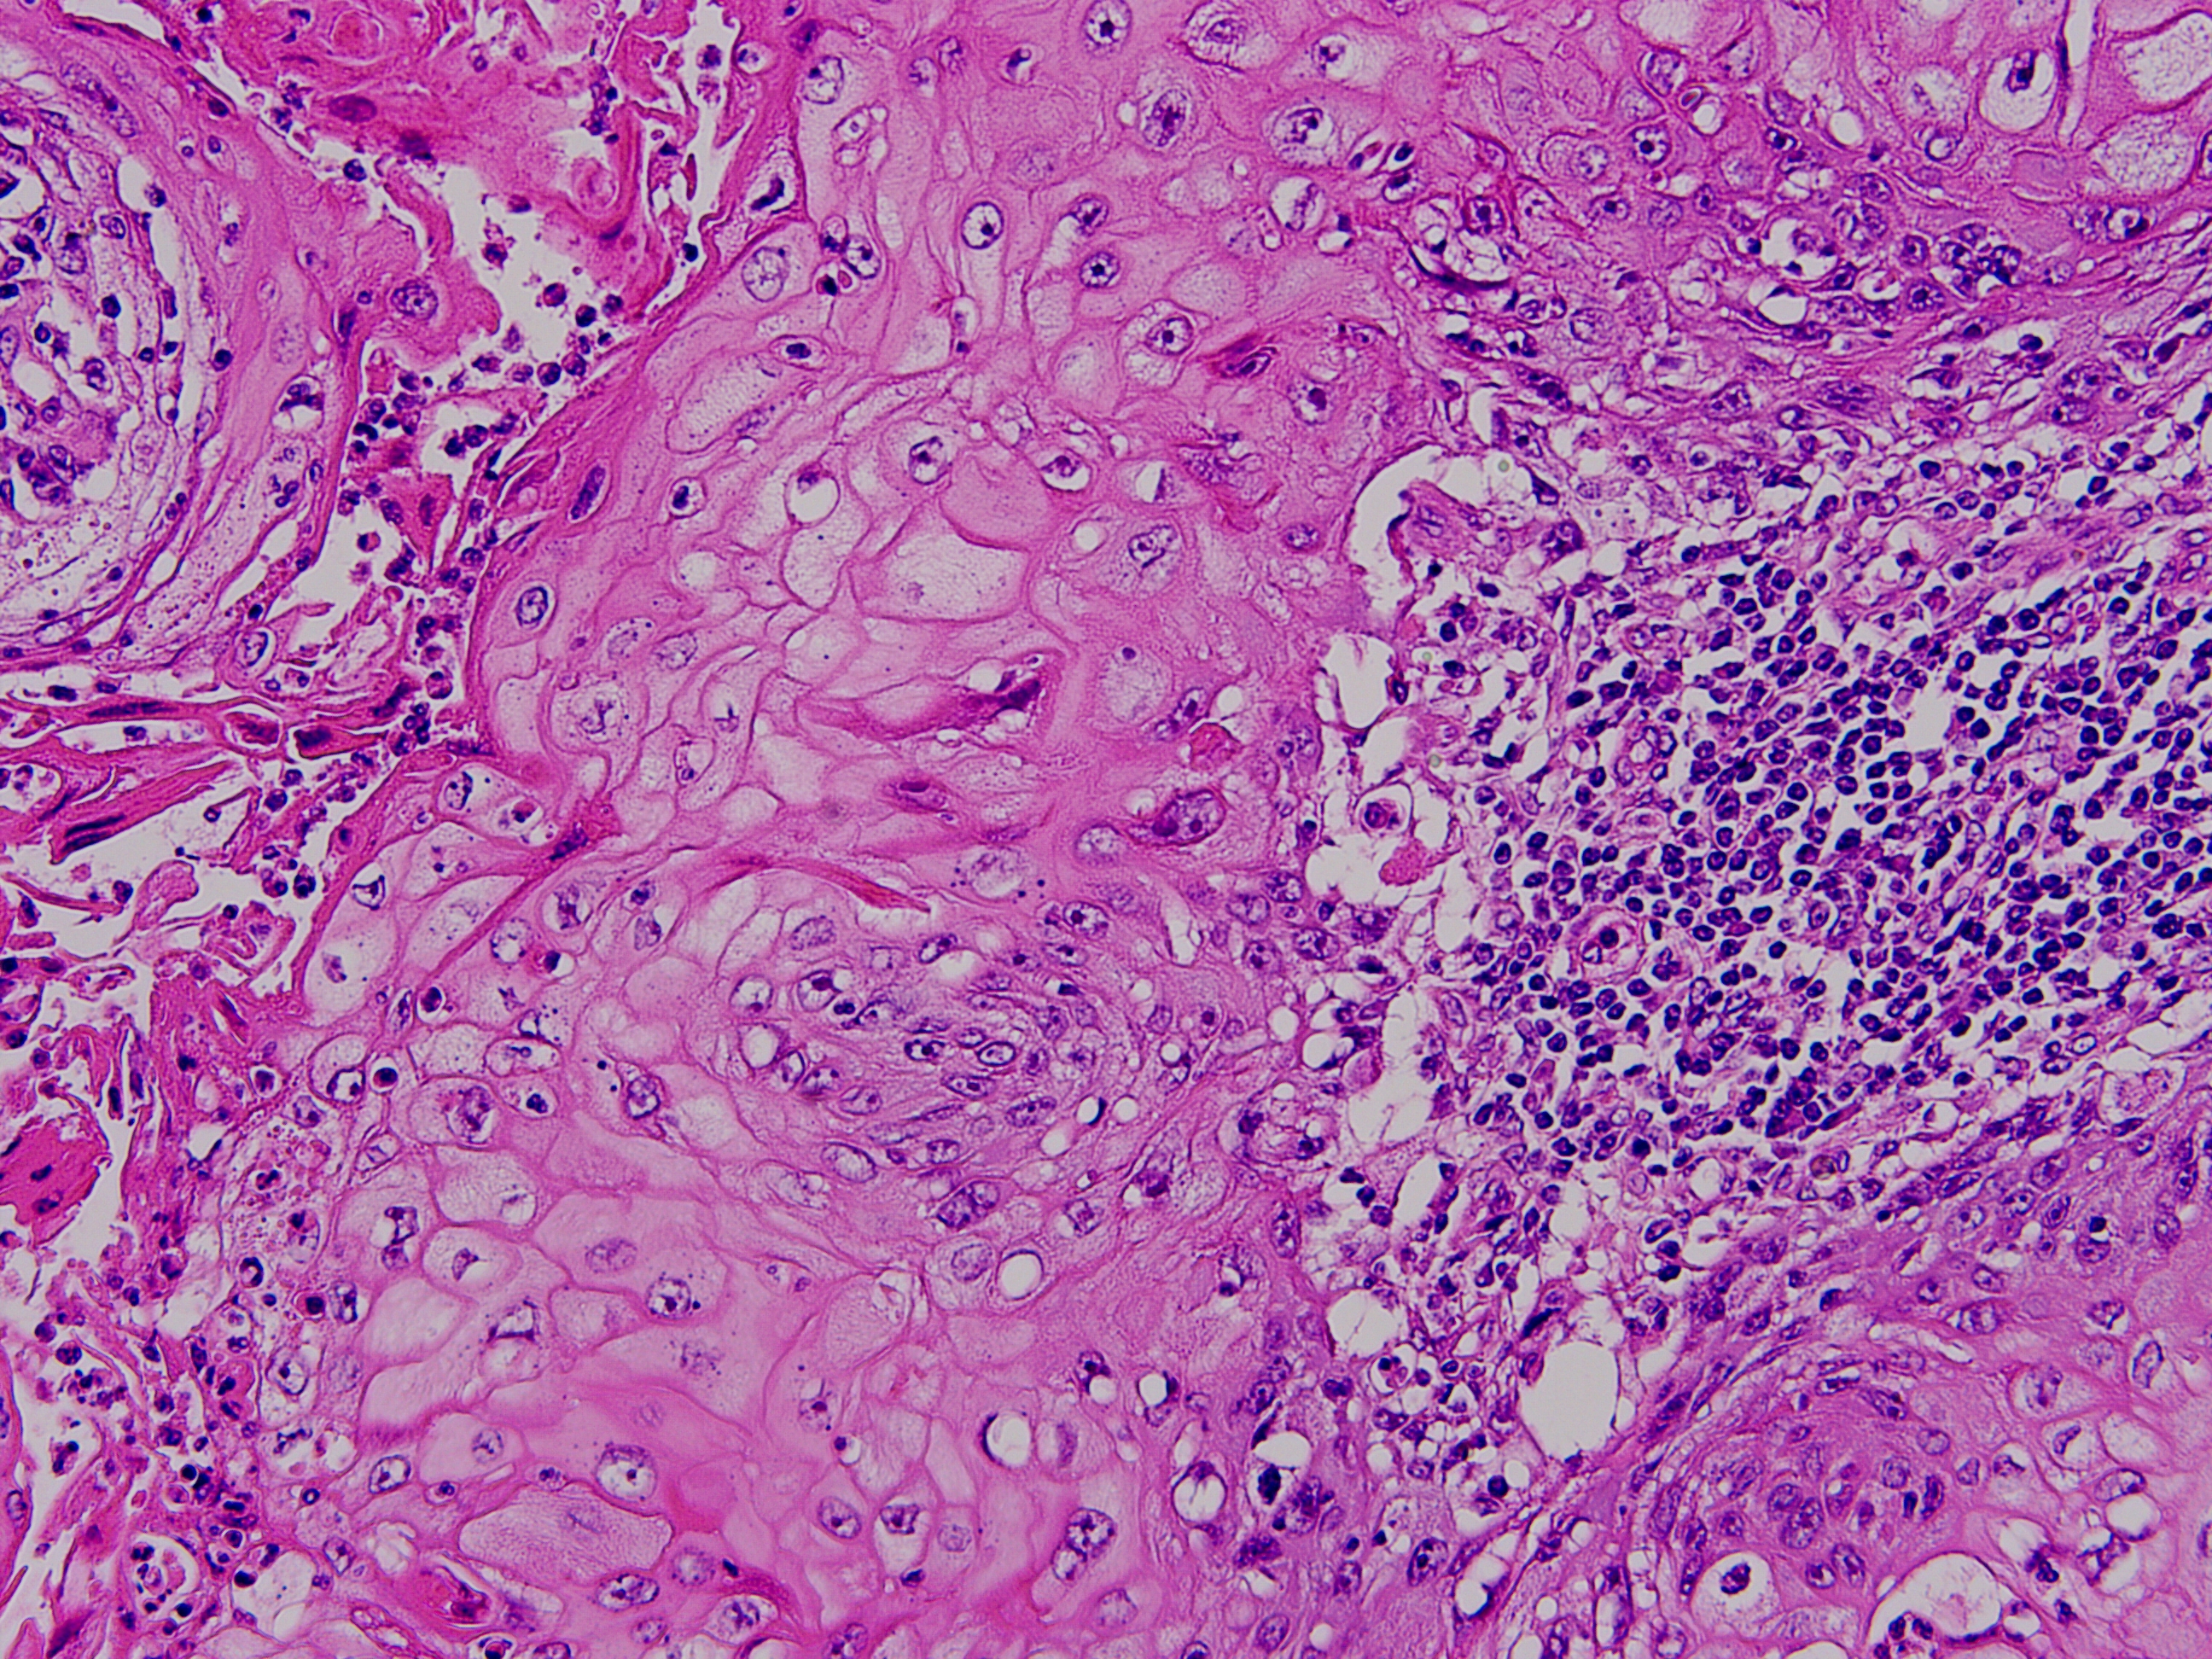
Image 1: H&E stain, original magnification x200.
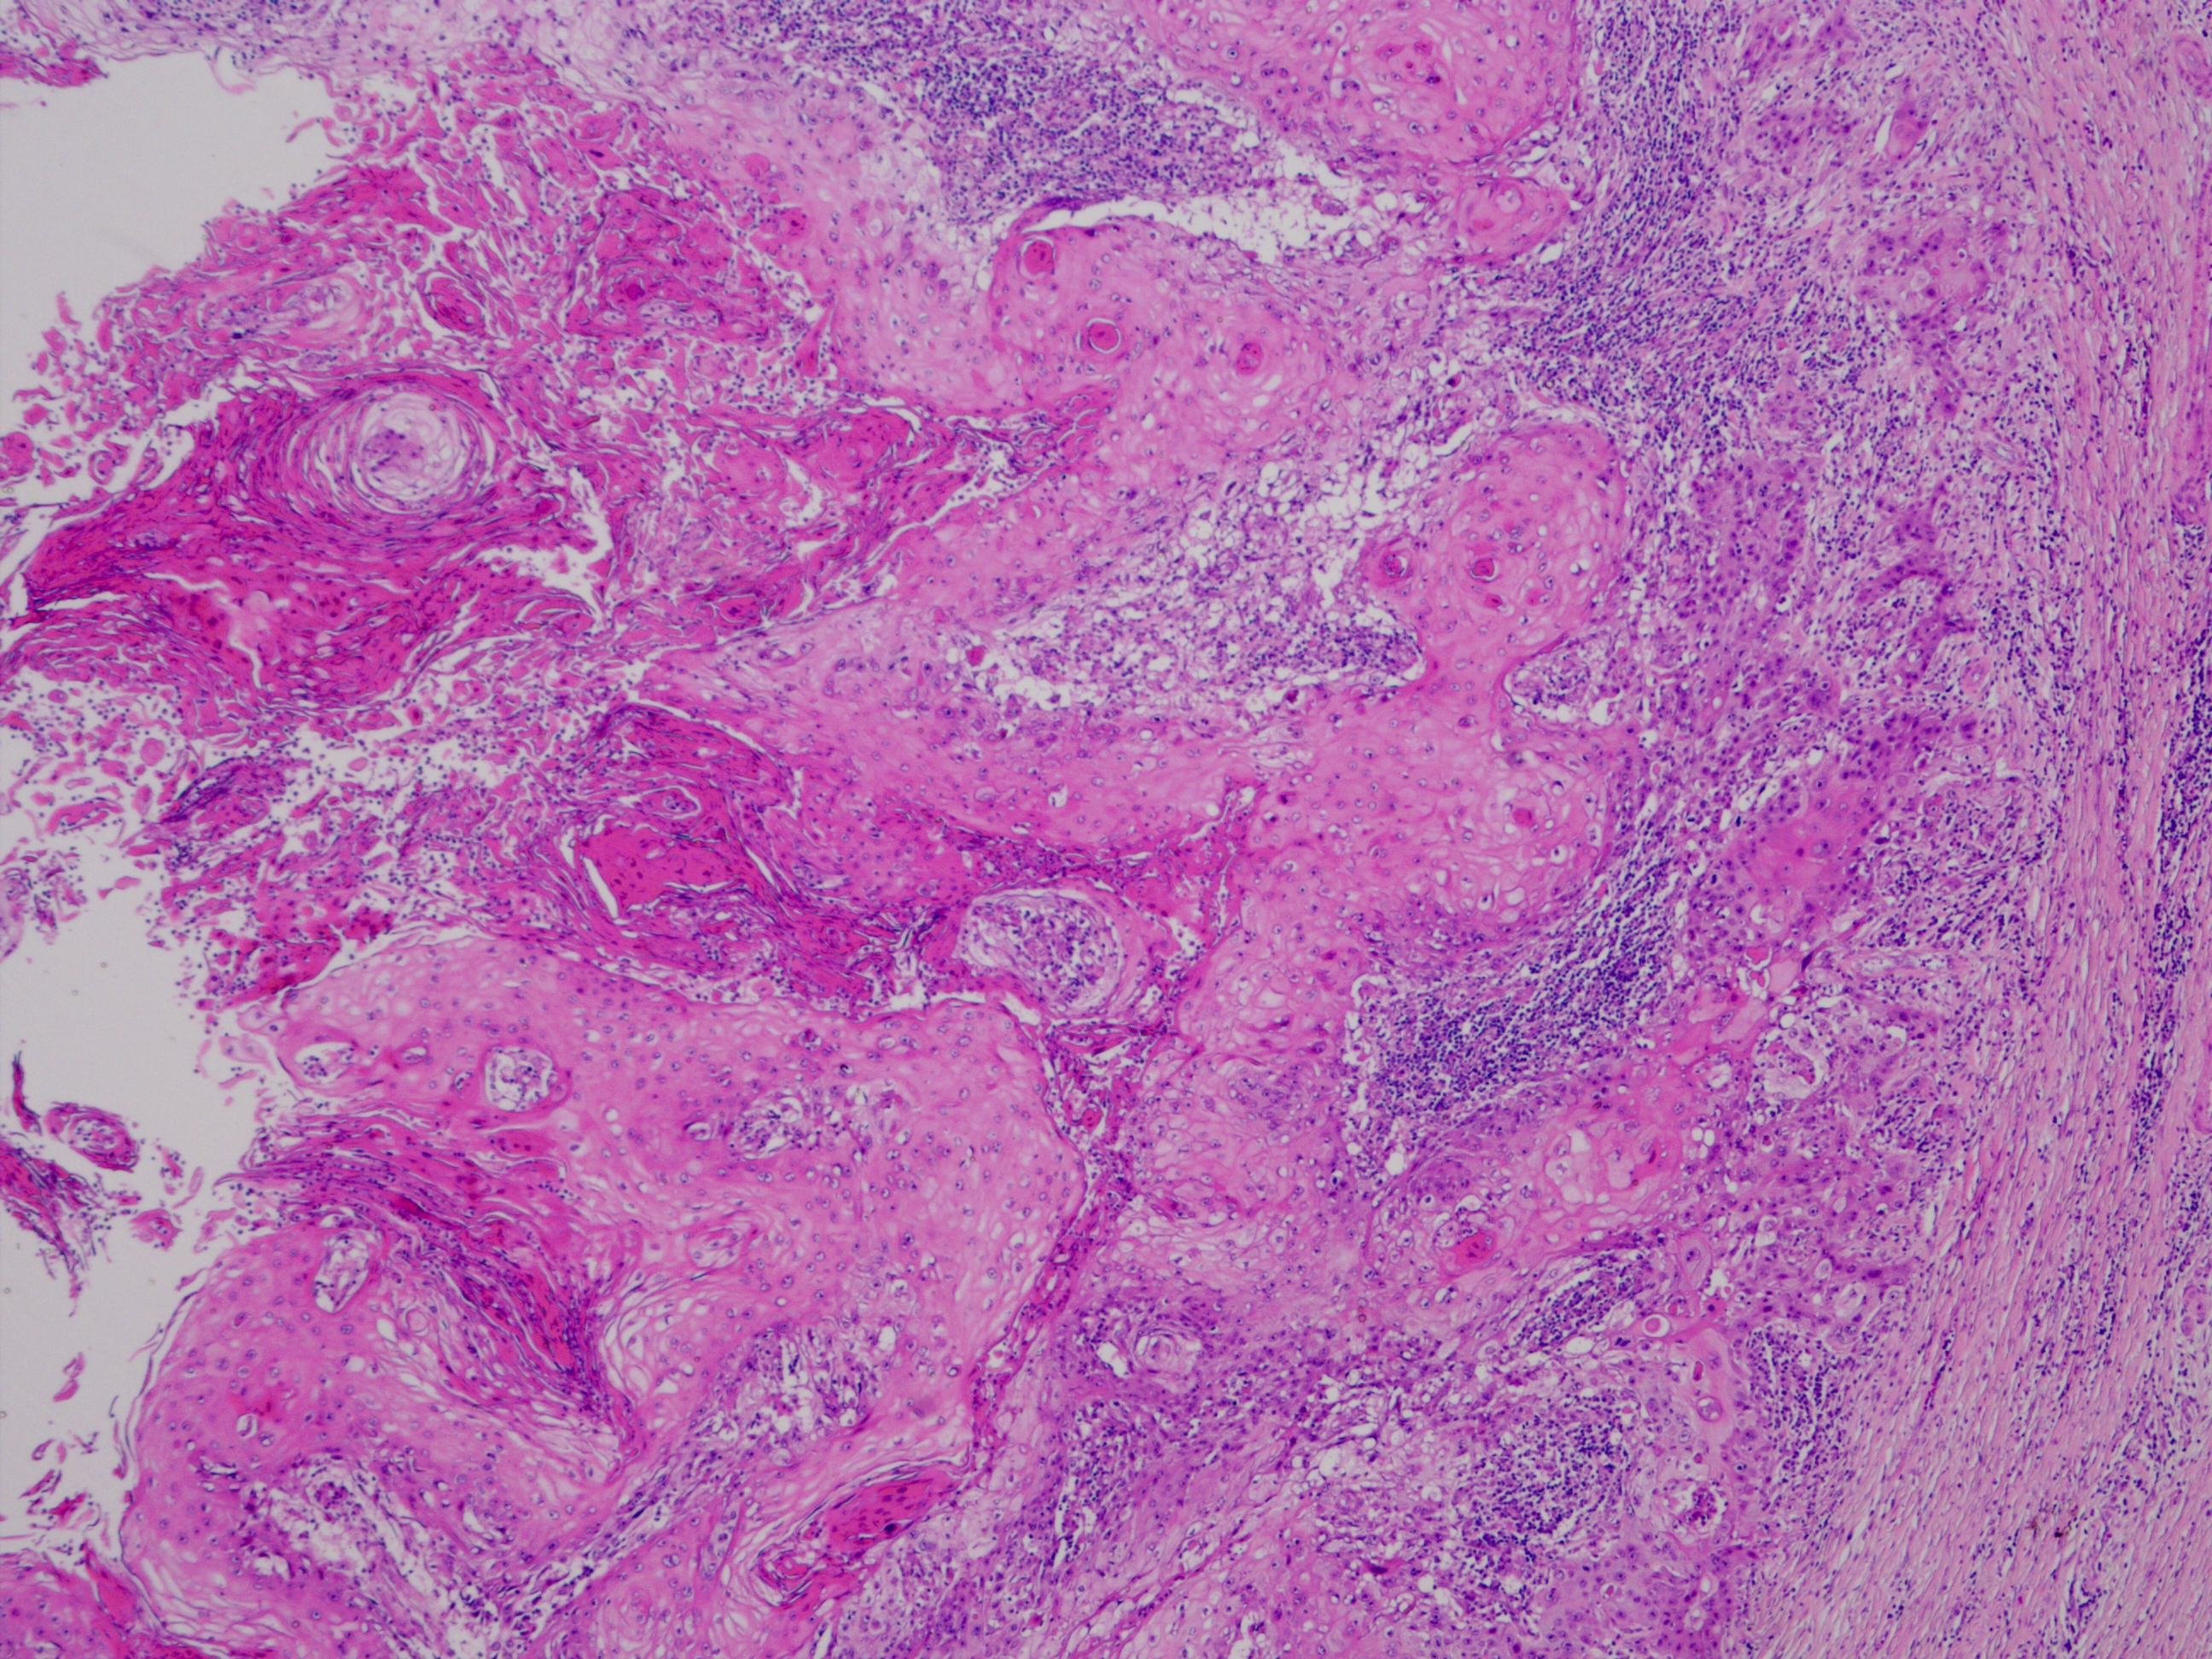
Image 2: H&E stain, original magnification x40.
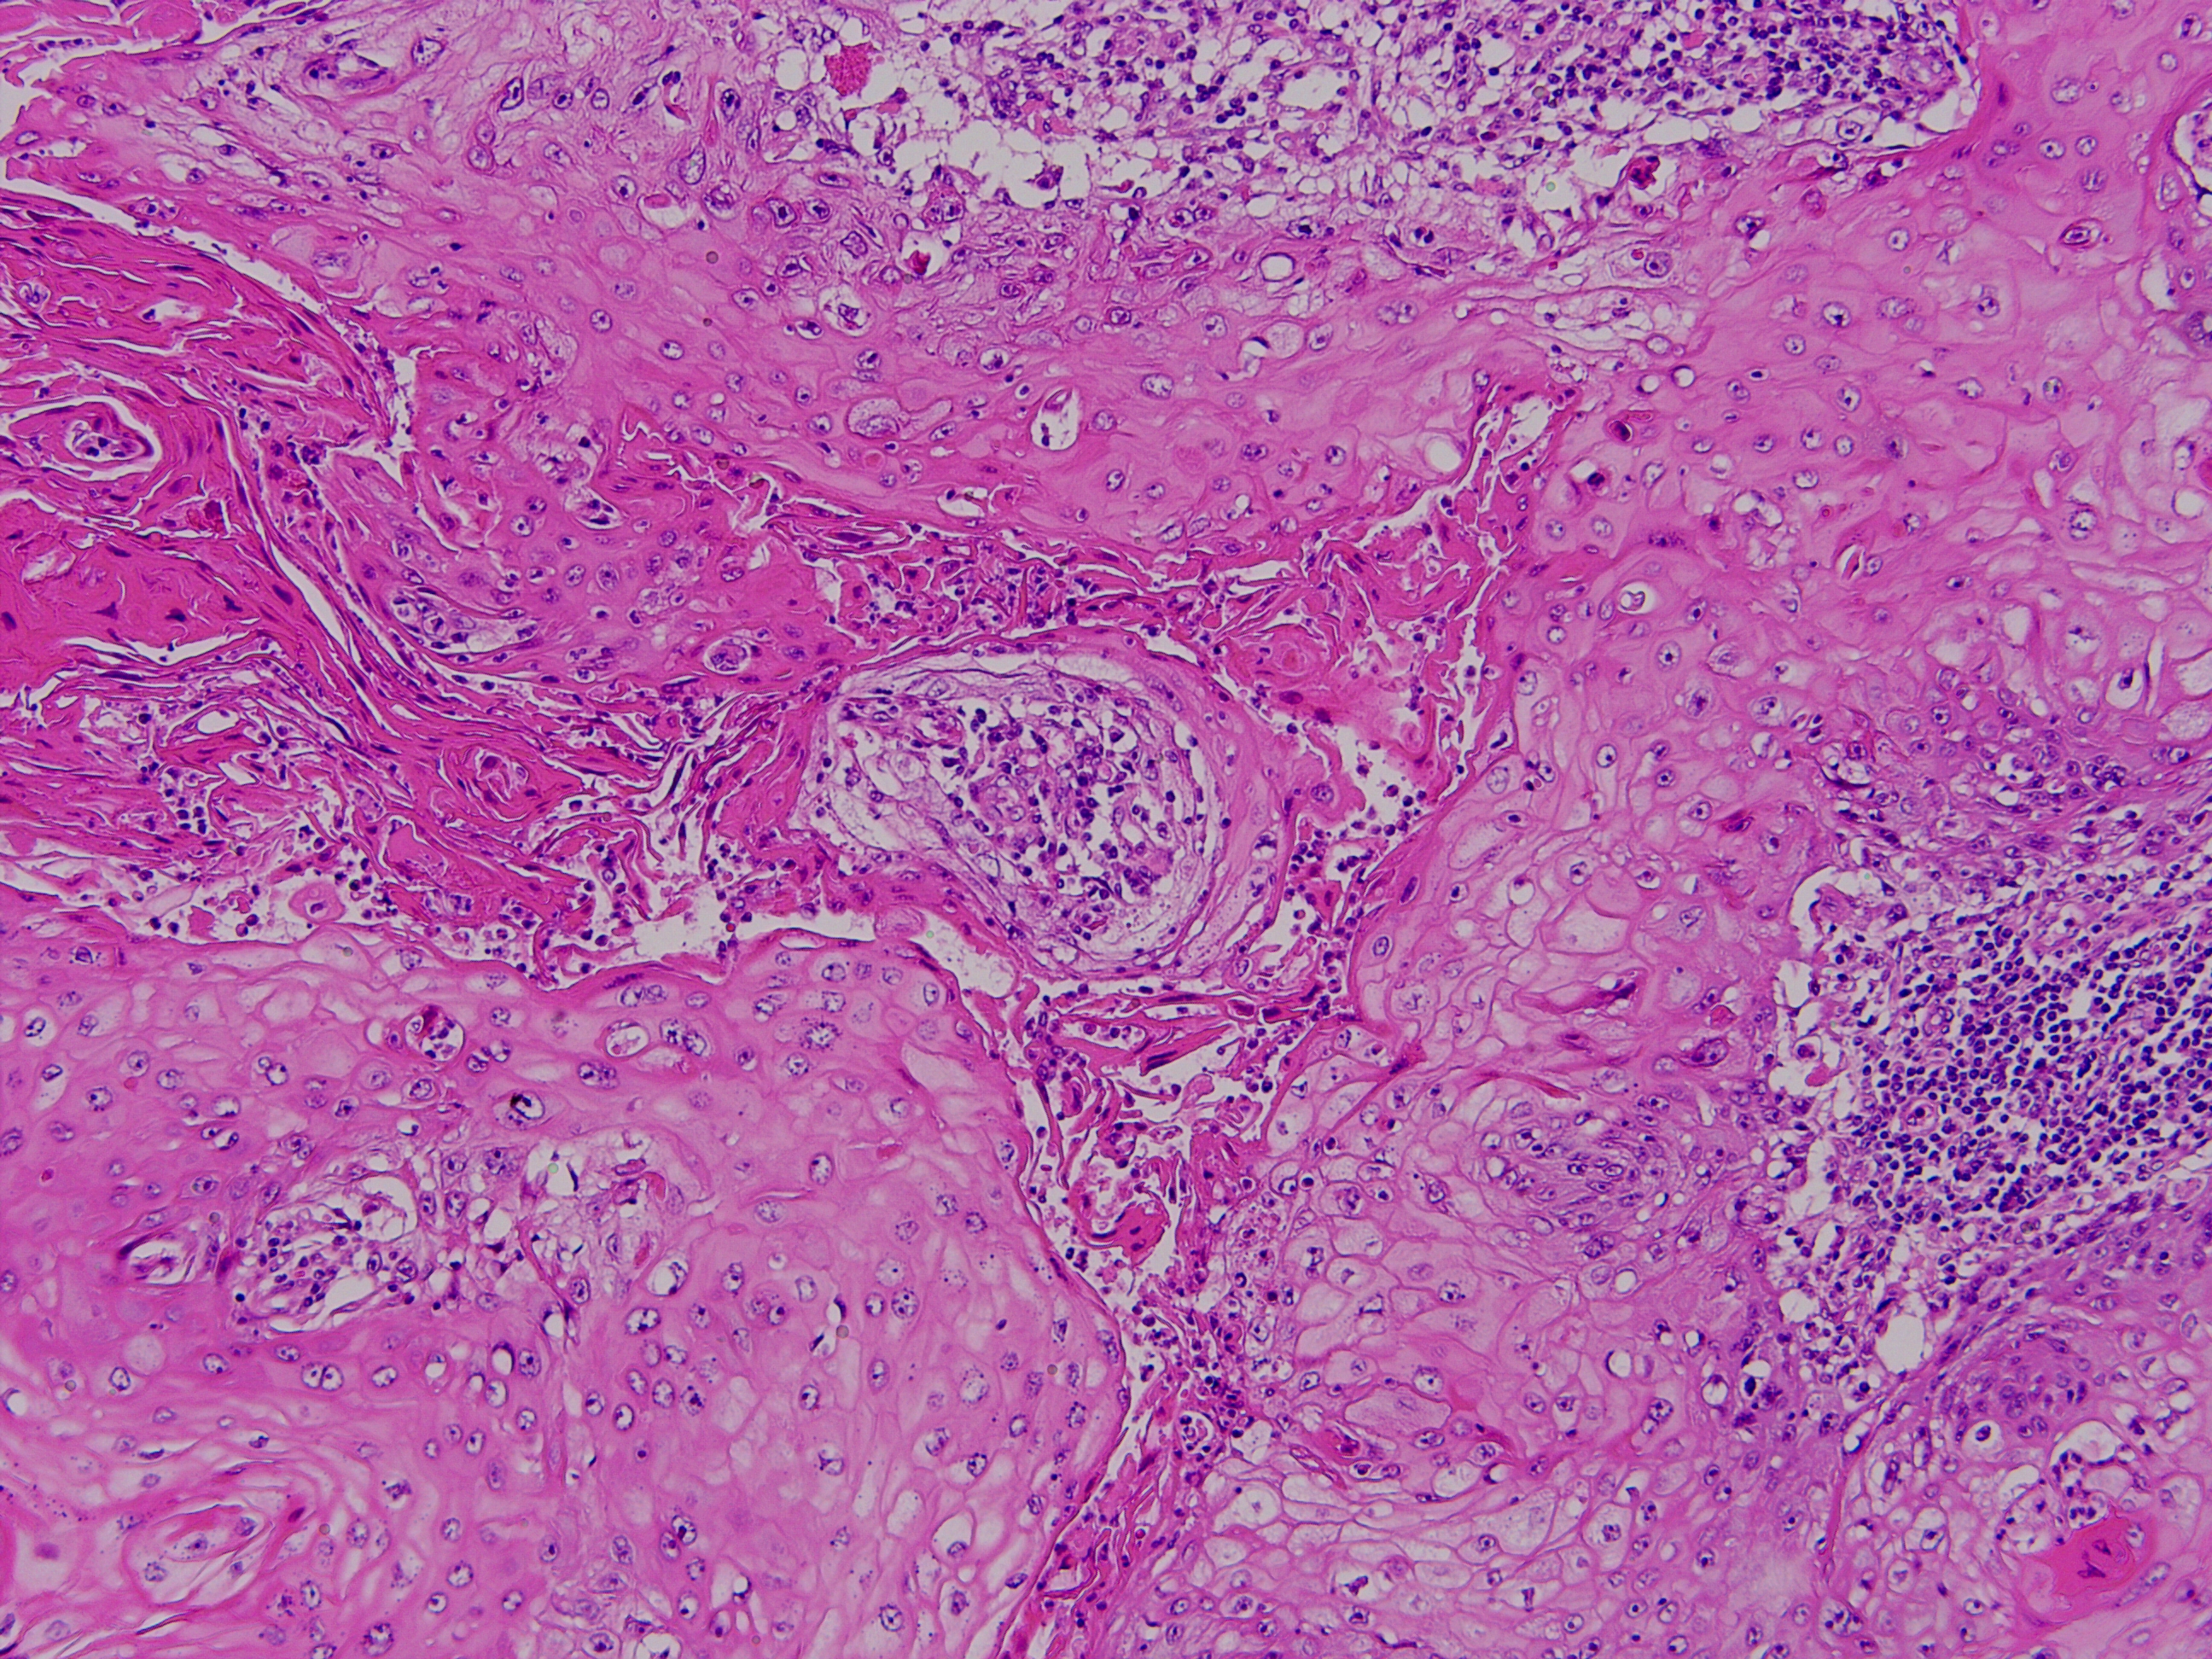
Image 3: H&E stain, original magnification x100.
H&E section from the gingiva or jaw showing the center of the lesion.
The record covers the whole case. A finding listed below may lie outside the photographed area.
The recorded diagnosis is squamous cell carcinoma. No evidence of perineural invasion (PNI), vascular invasion or metastasis to head and neck lymph nodes is recorded. The resection margin was positive.